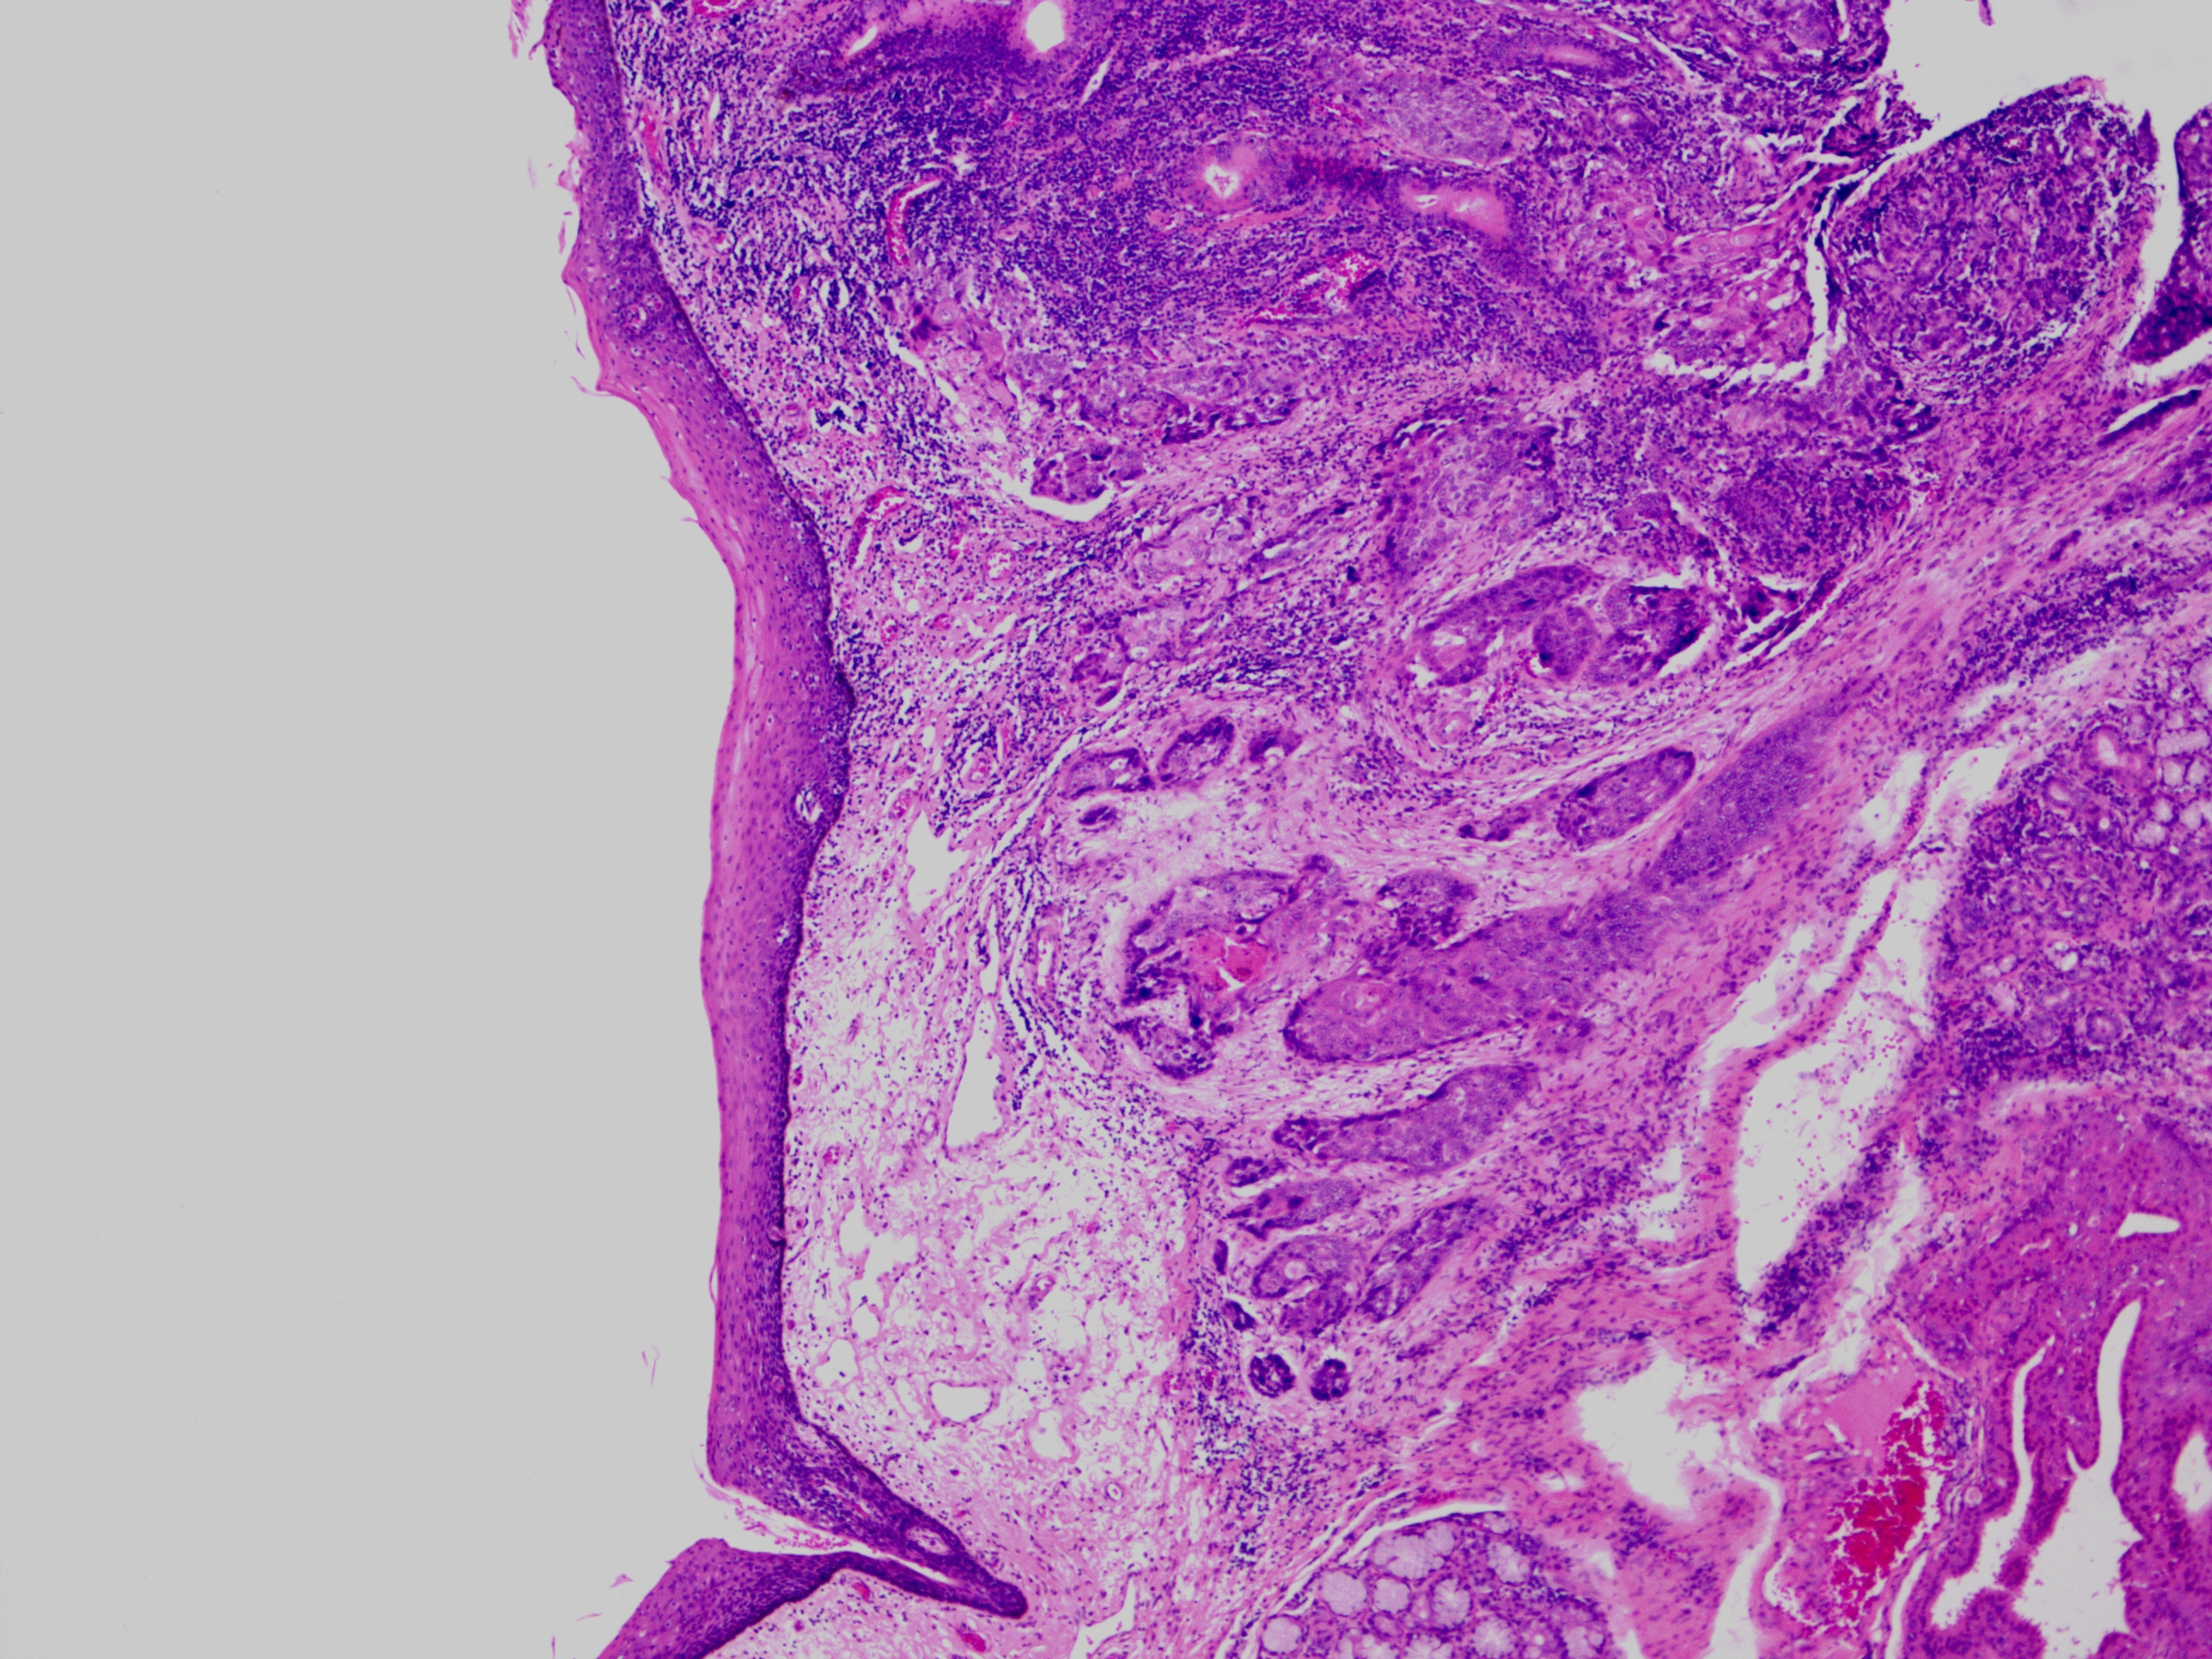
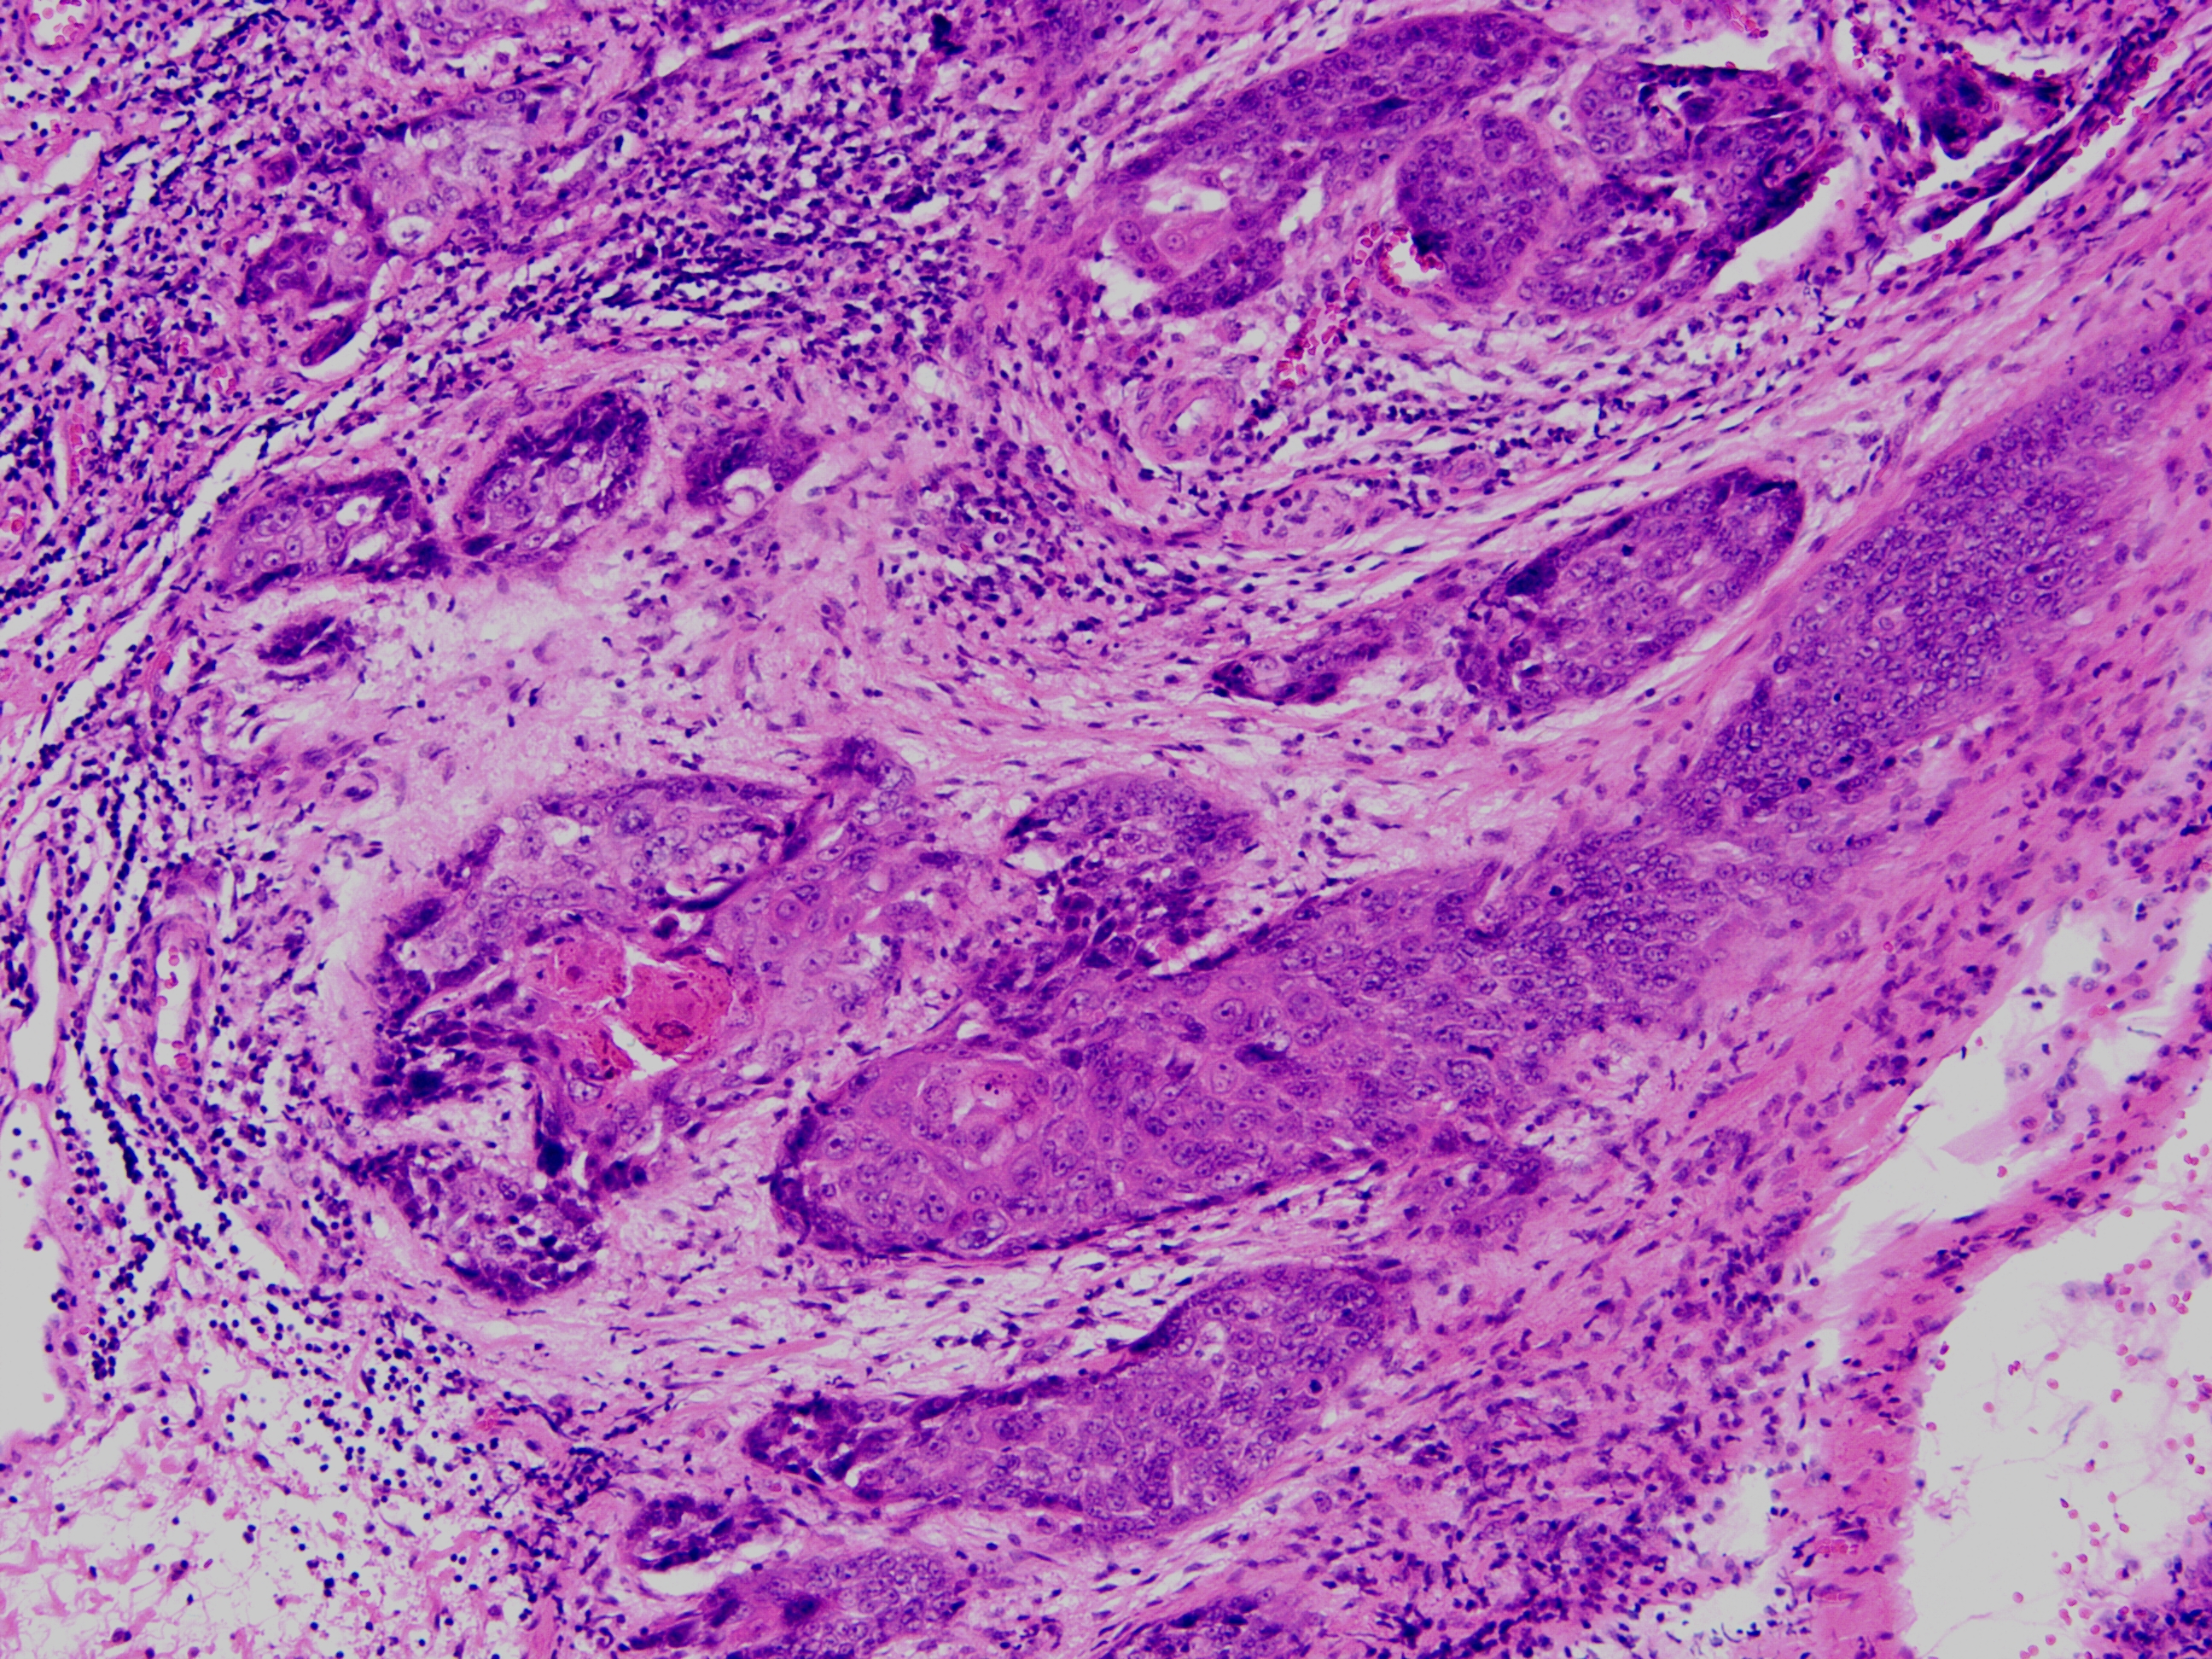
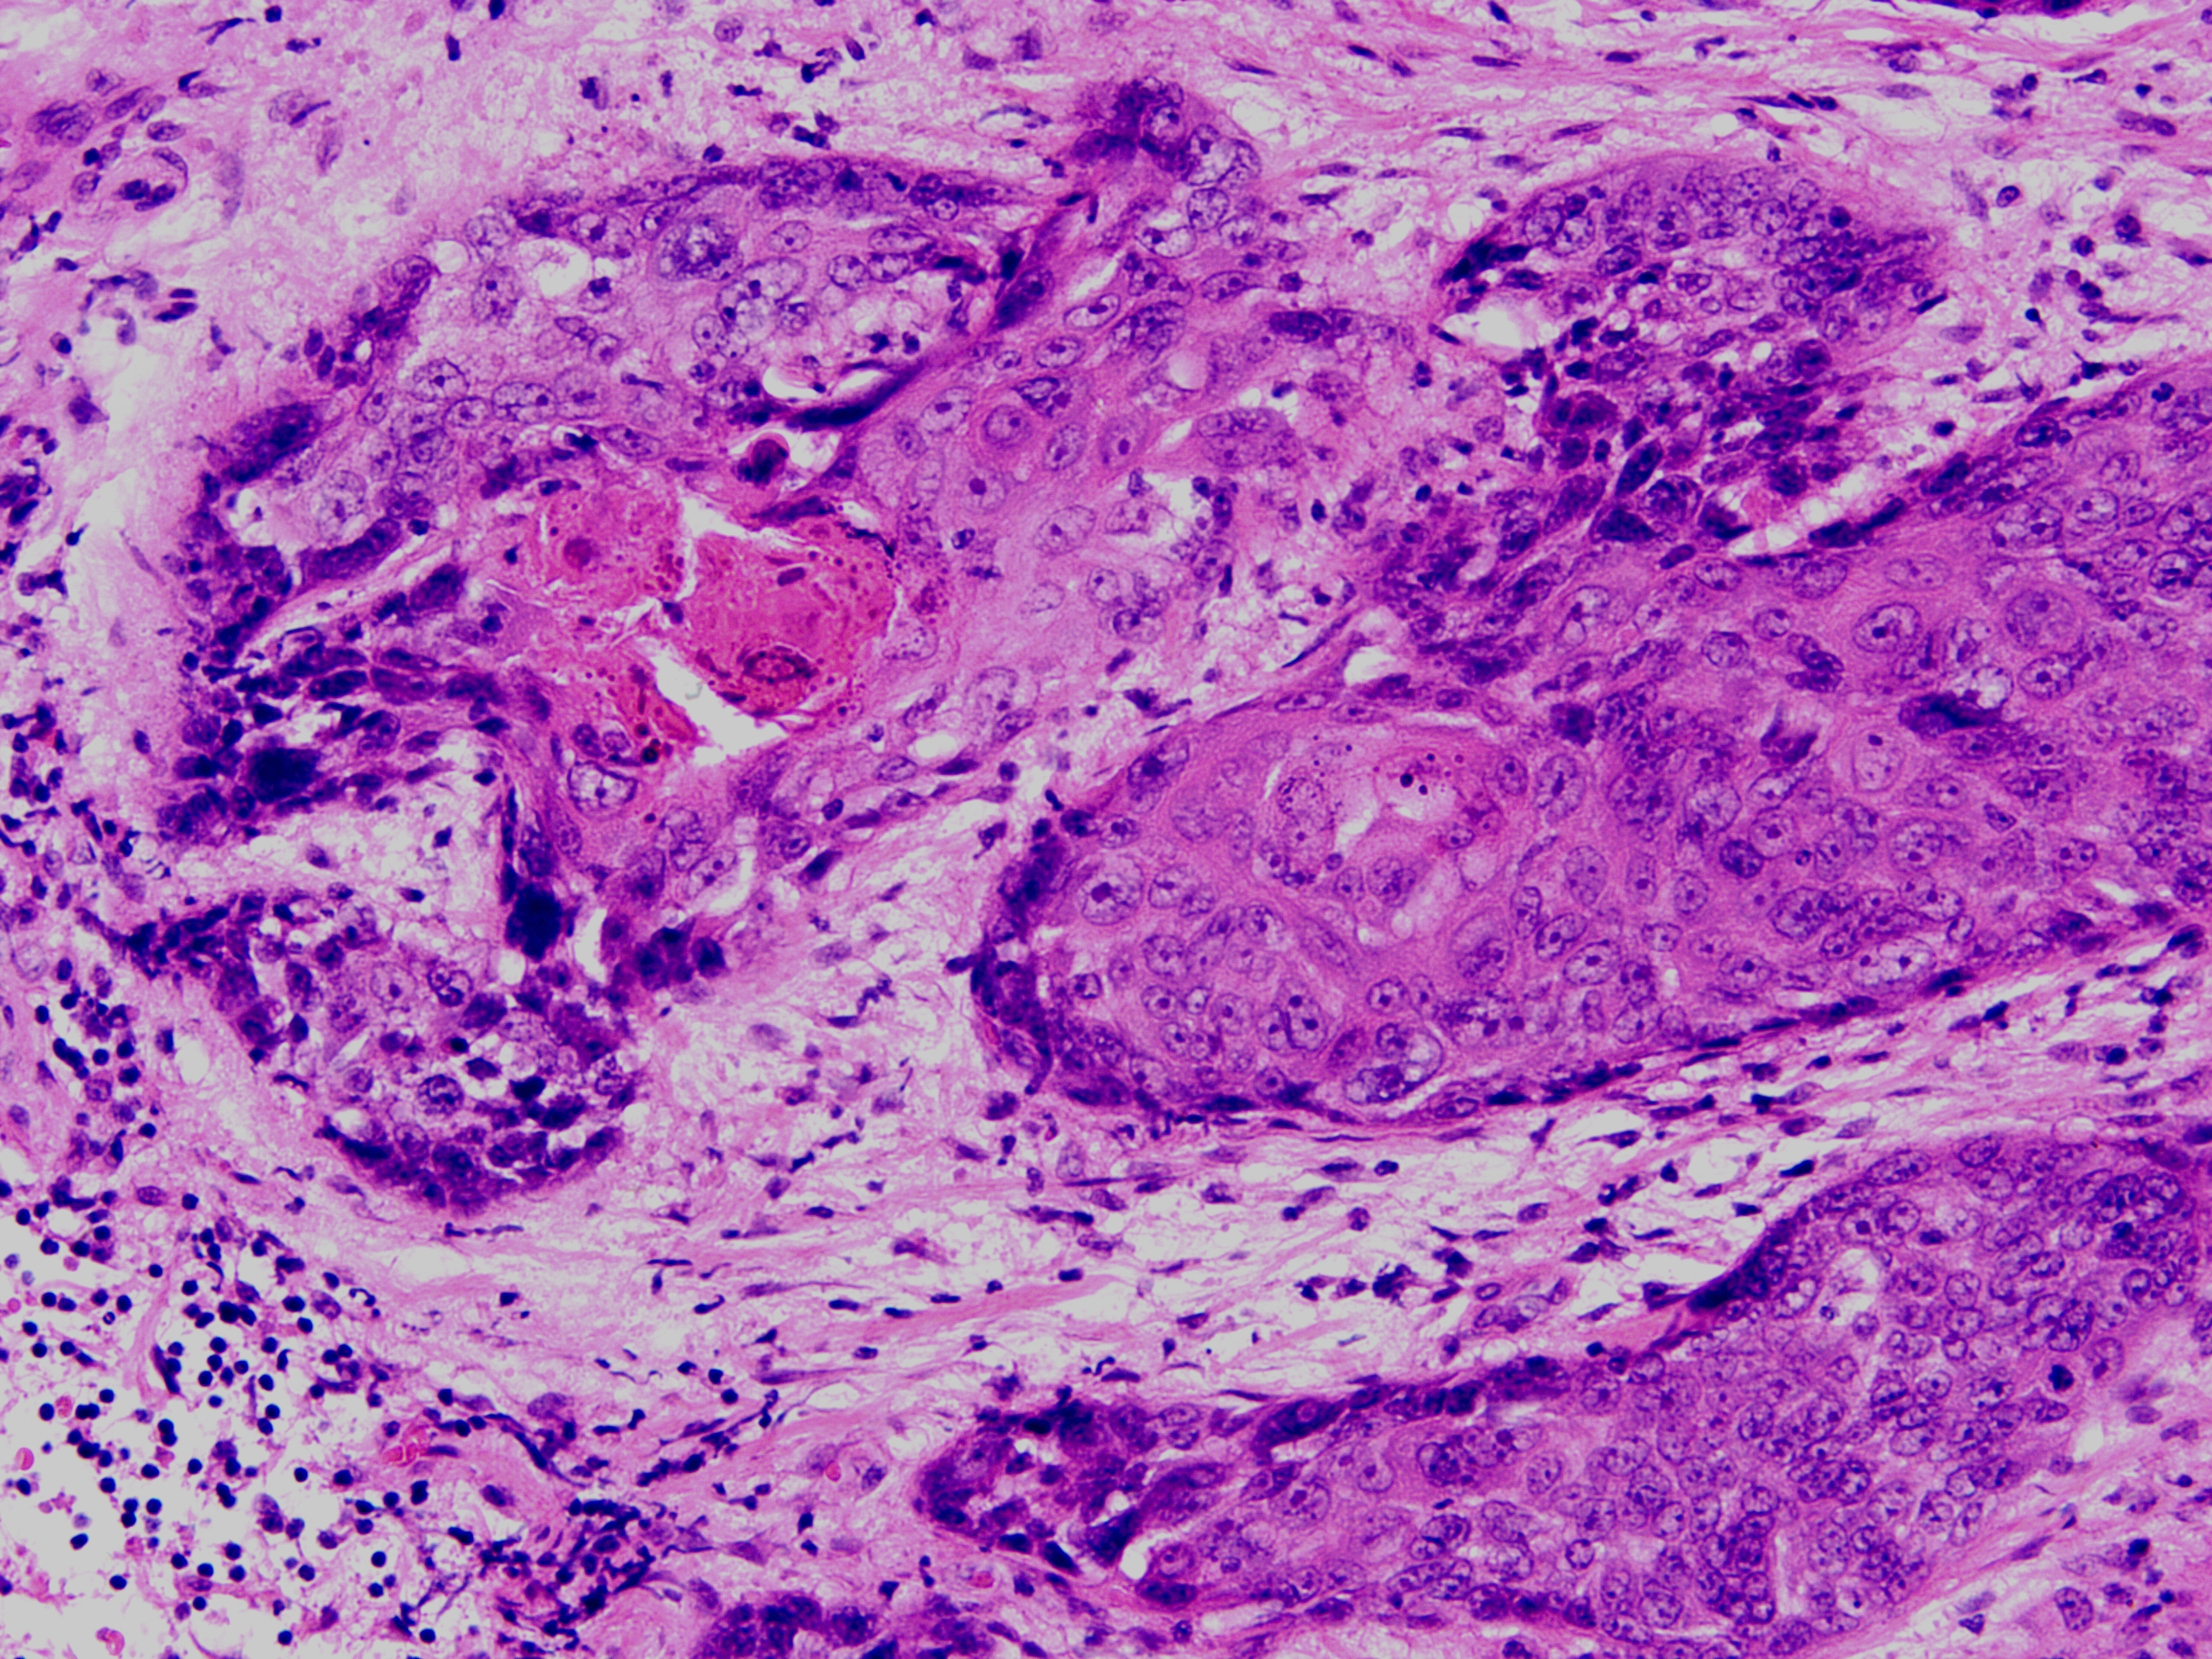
H&E-stained tissue from a patient who had surgery for a lesion of the tongue. The photos show the lesion at original magnifications of x40, x100 and x200, in that order.
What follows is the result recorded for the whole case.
Pathology gave a diagnosis of moderately differentiated oral squamous cell carcinoma.